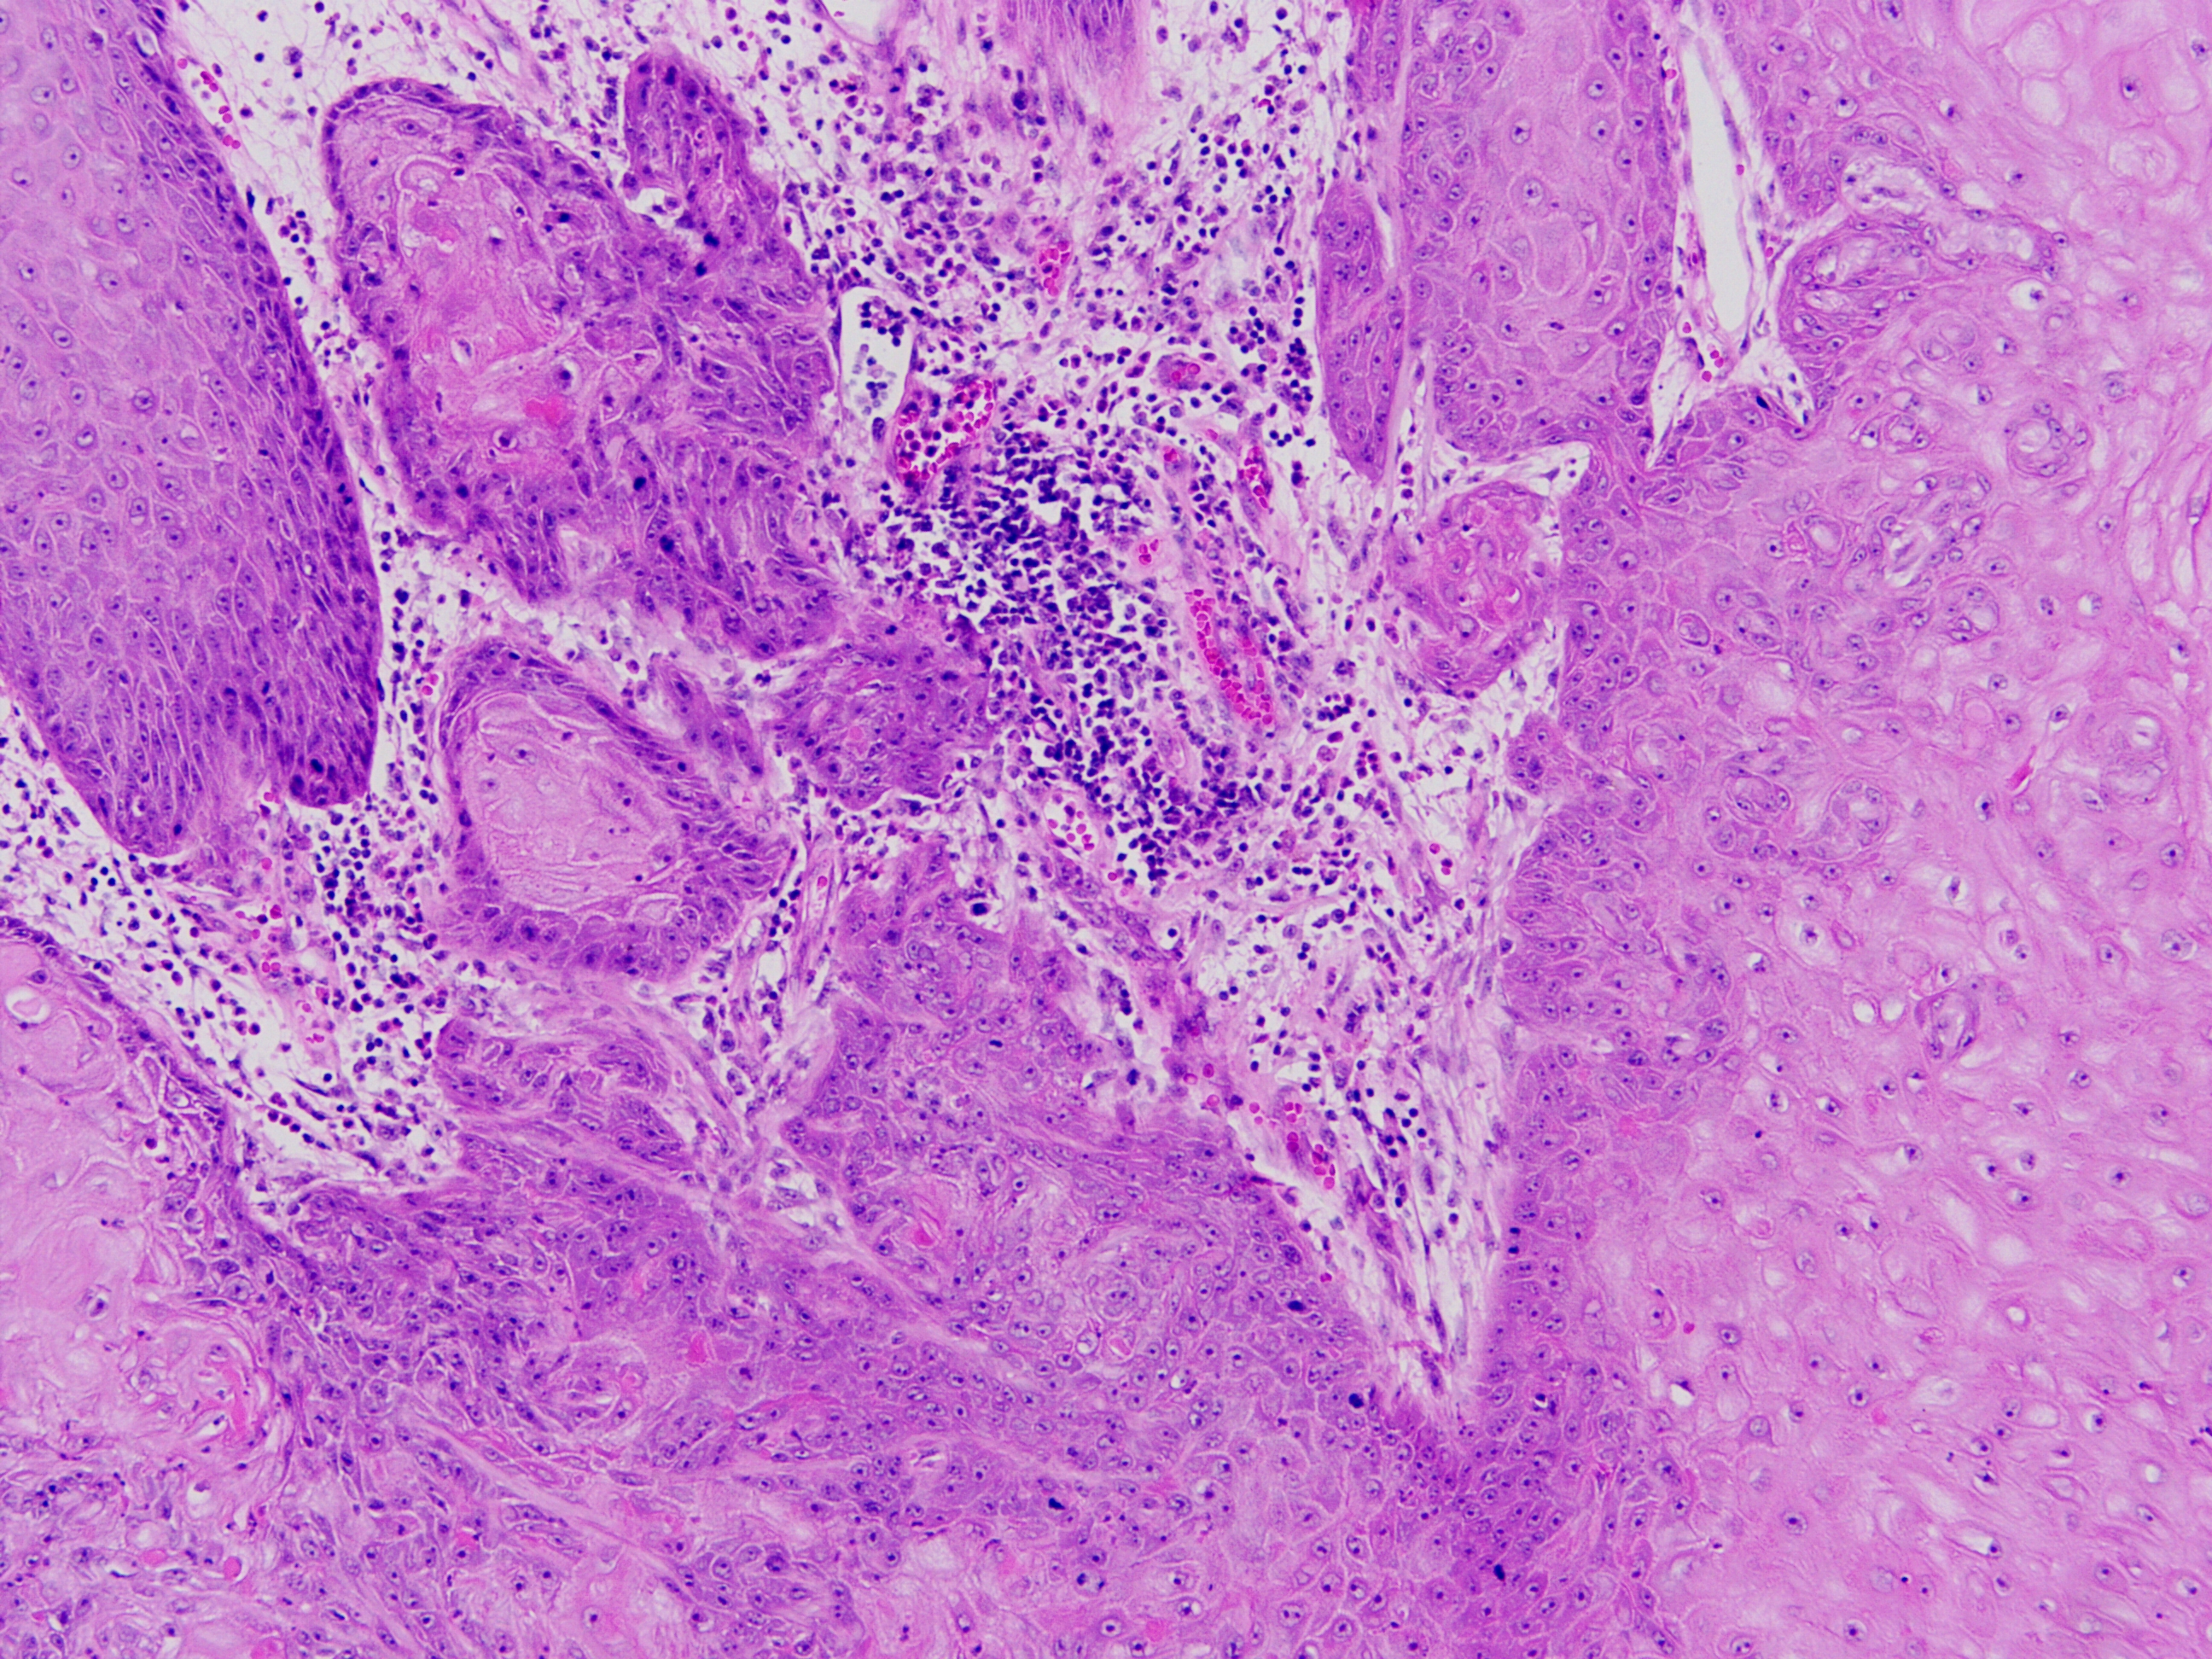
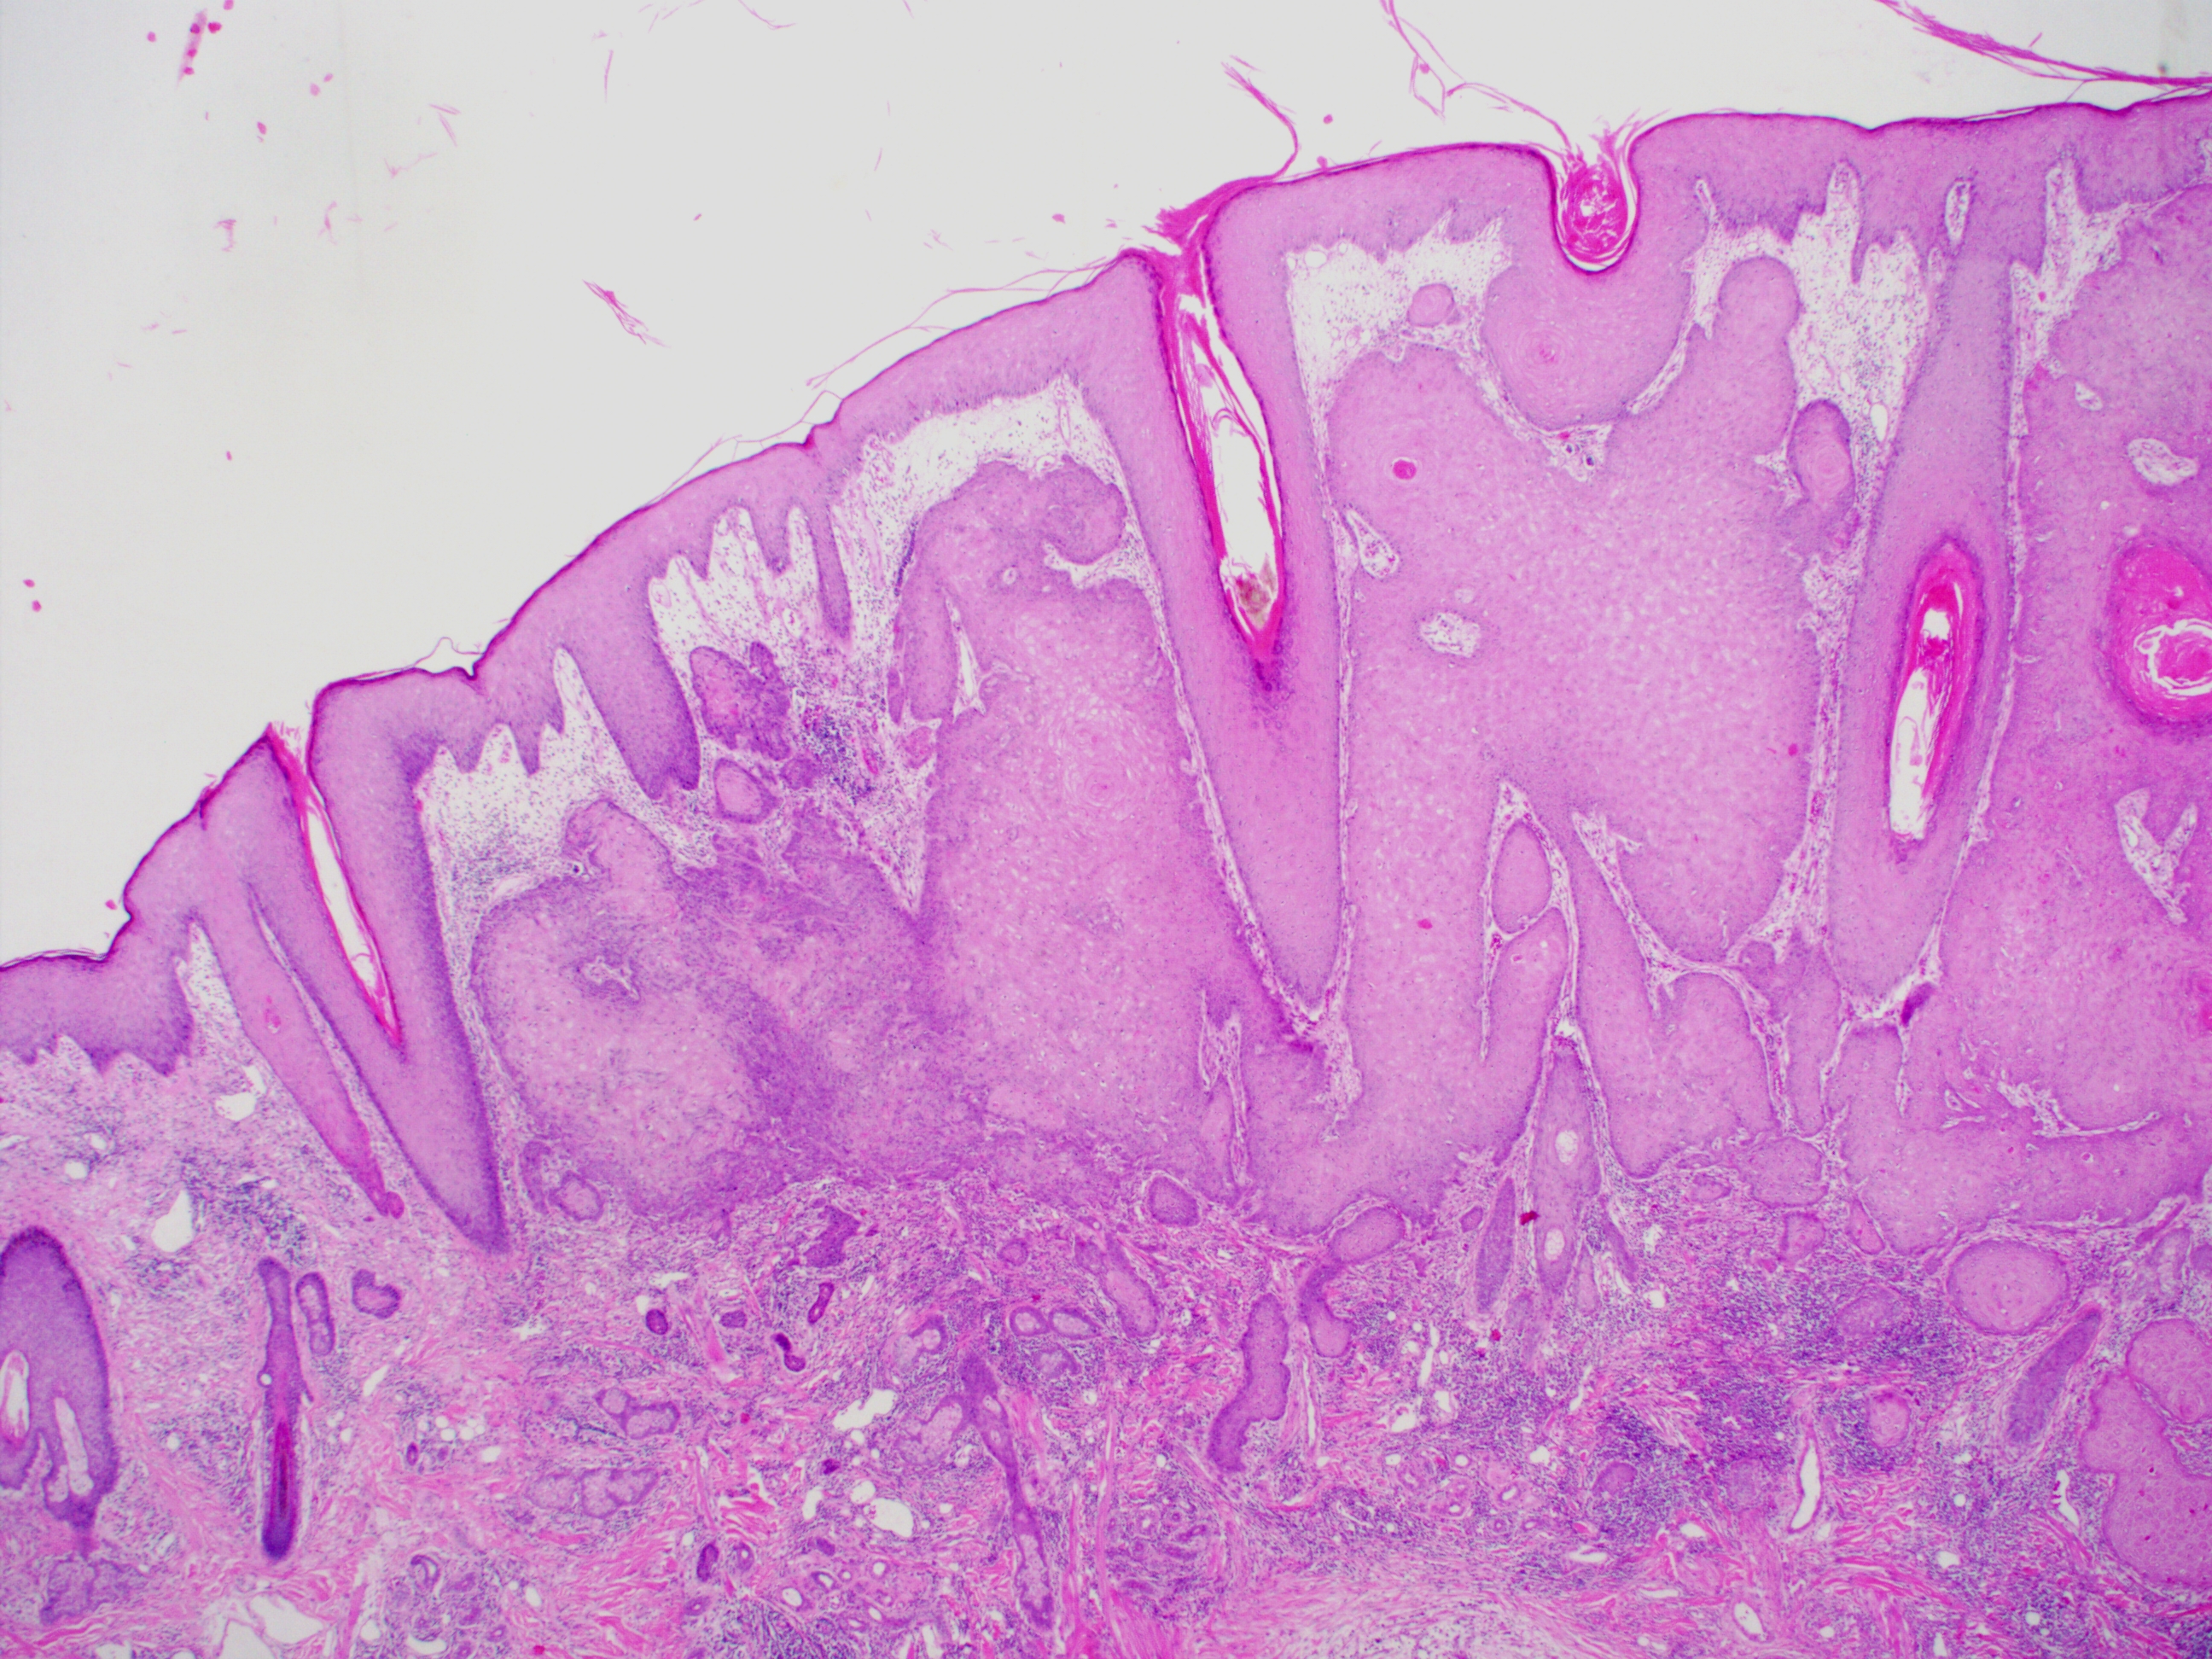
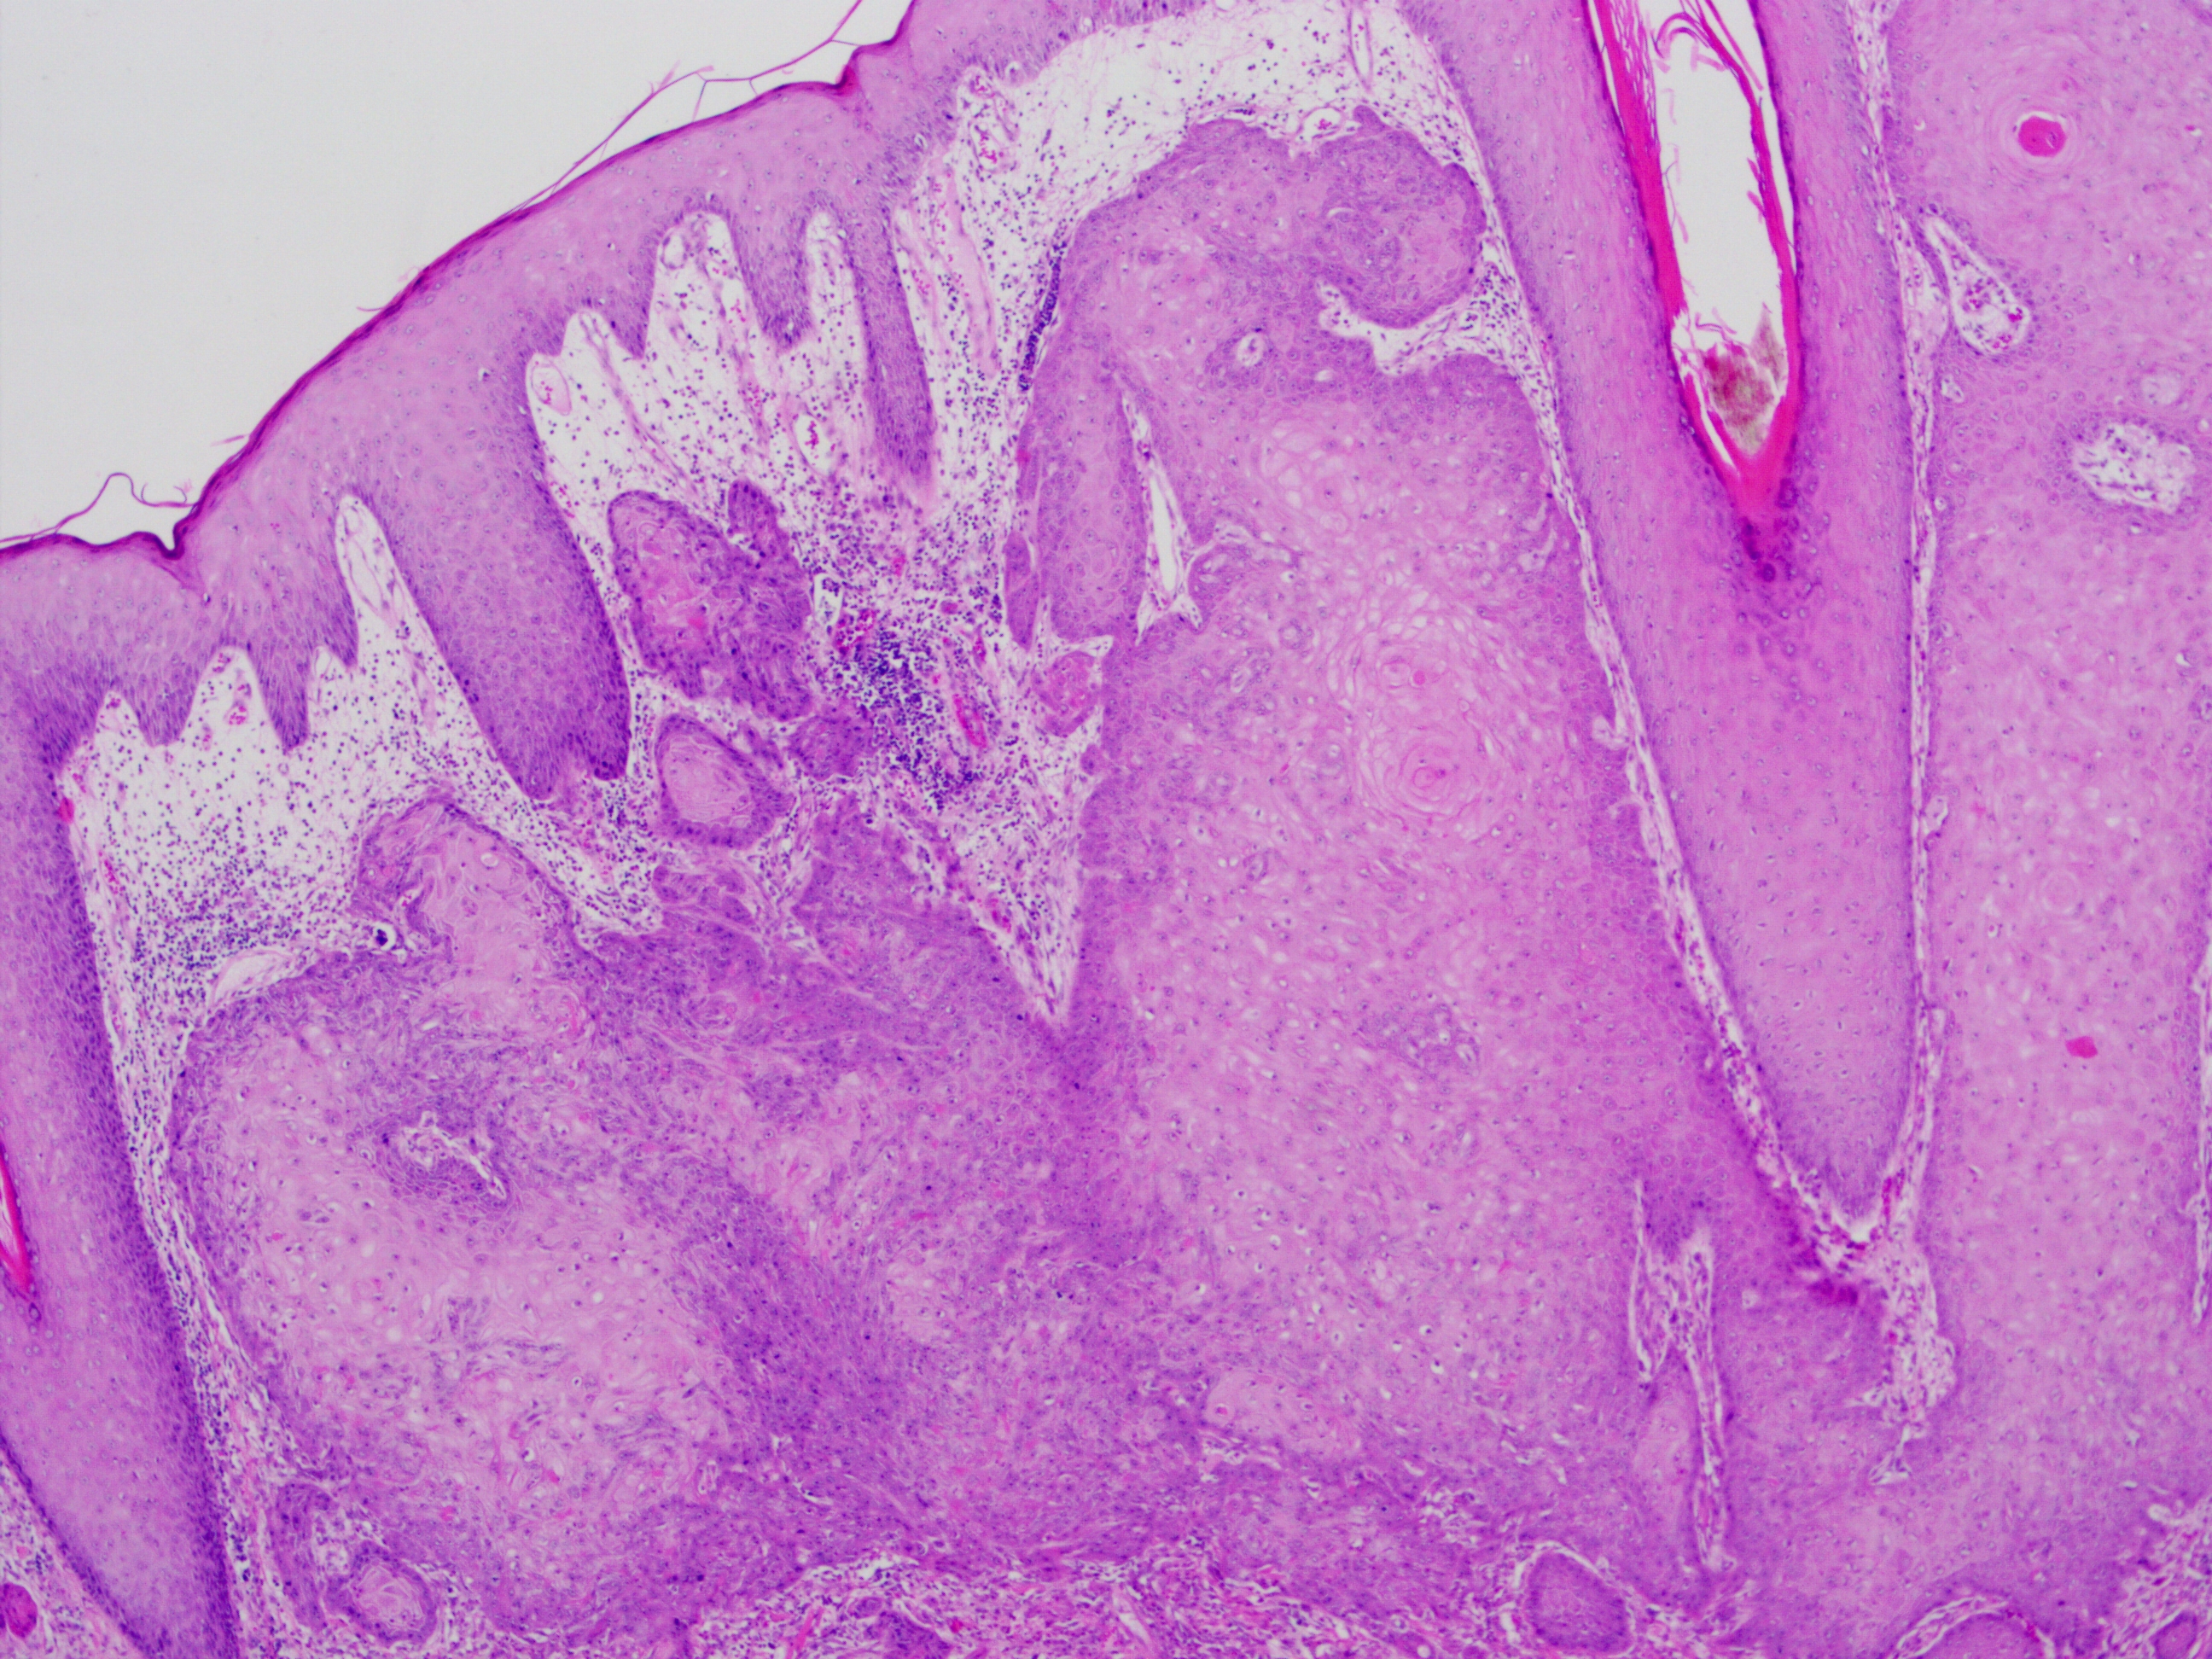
Histology of a lesion of the oral cavity or oropharynx (H&E). The pathologist photographed the tumor at ×100, ×20 and ×40, in that order.
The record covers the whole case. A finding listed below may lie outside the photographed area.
{
  "diagnosis": "squamous cell carcinoma",
  "differentiation": "well differentiated",
  "recorded_in_chart": {
    "perineural_invasion": true,
    "vascular_invasion": false,
    "resection_margin": "clear of tumor"
  }
}